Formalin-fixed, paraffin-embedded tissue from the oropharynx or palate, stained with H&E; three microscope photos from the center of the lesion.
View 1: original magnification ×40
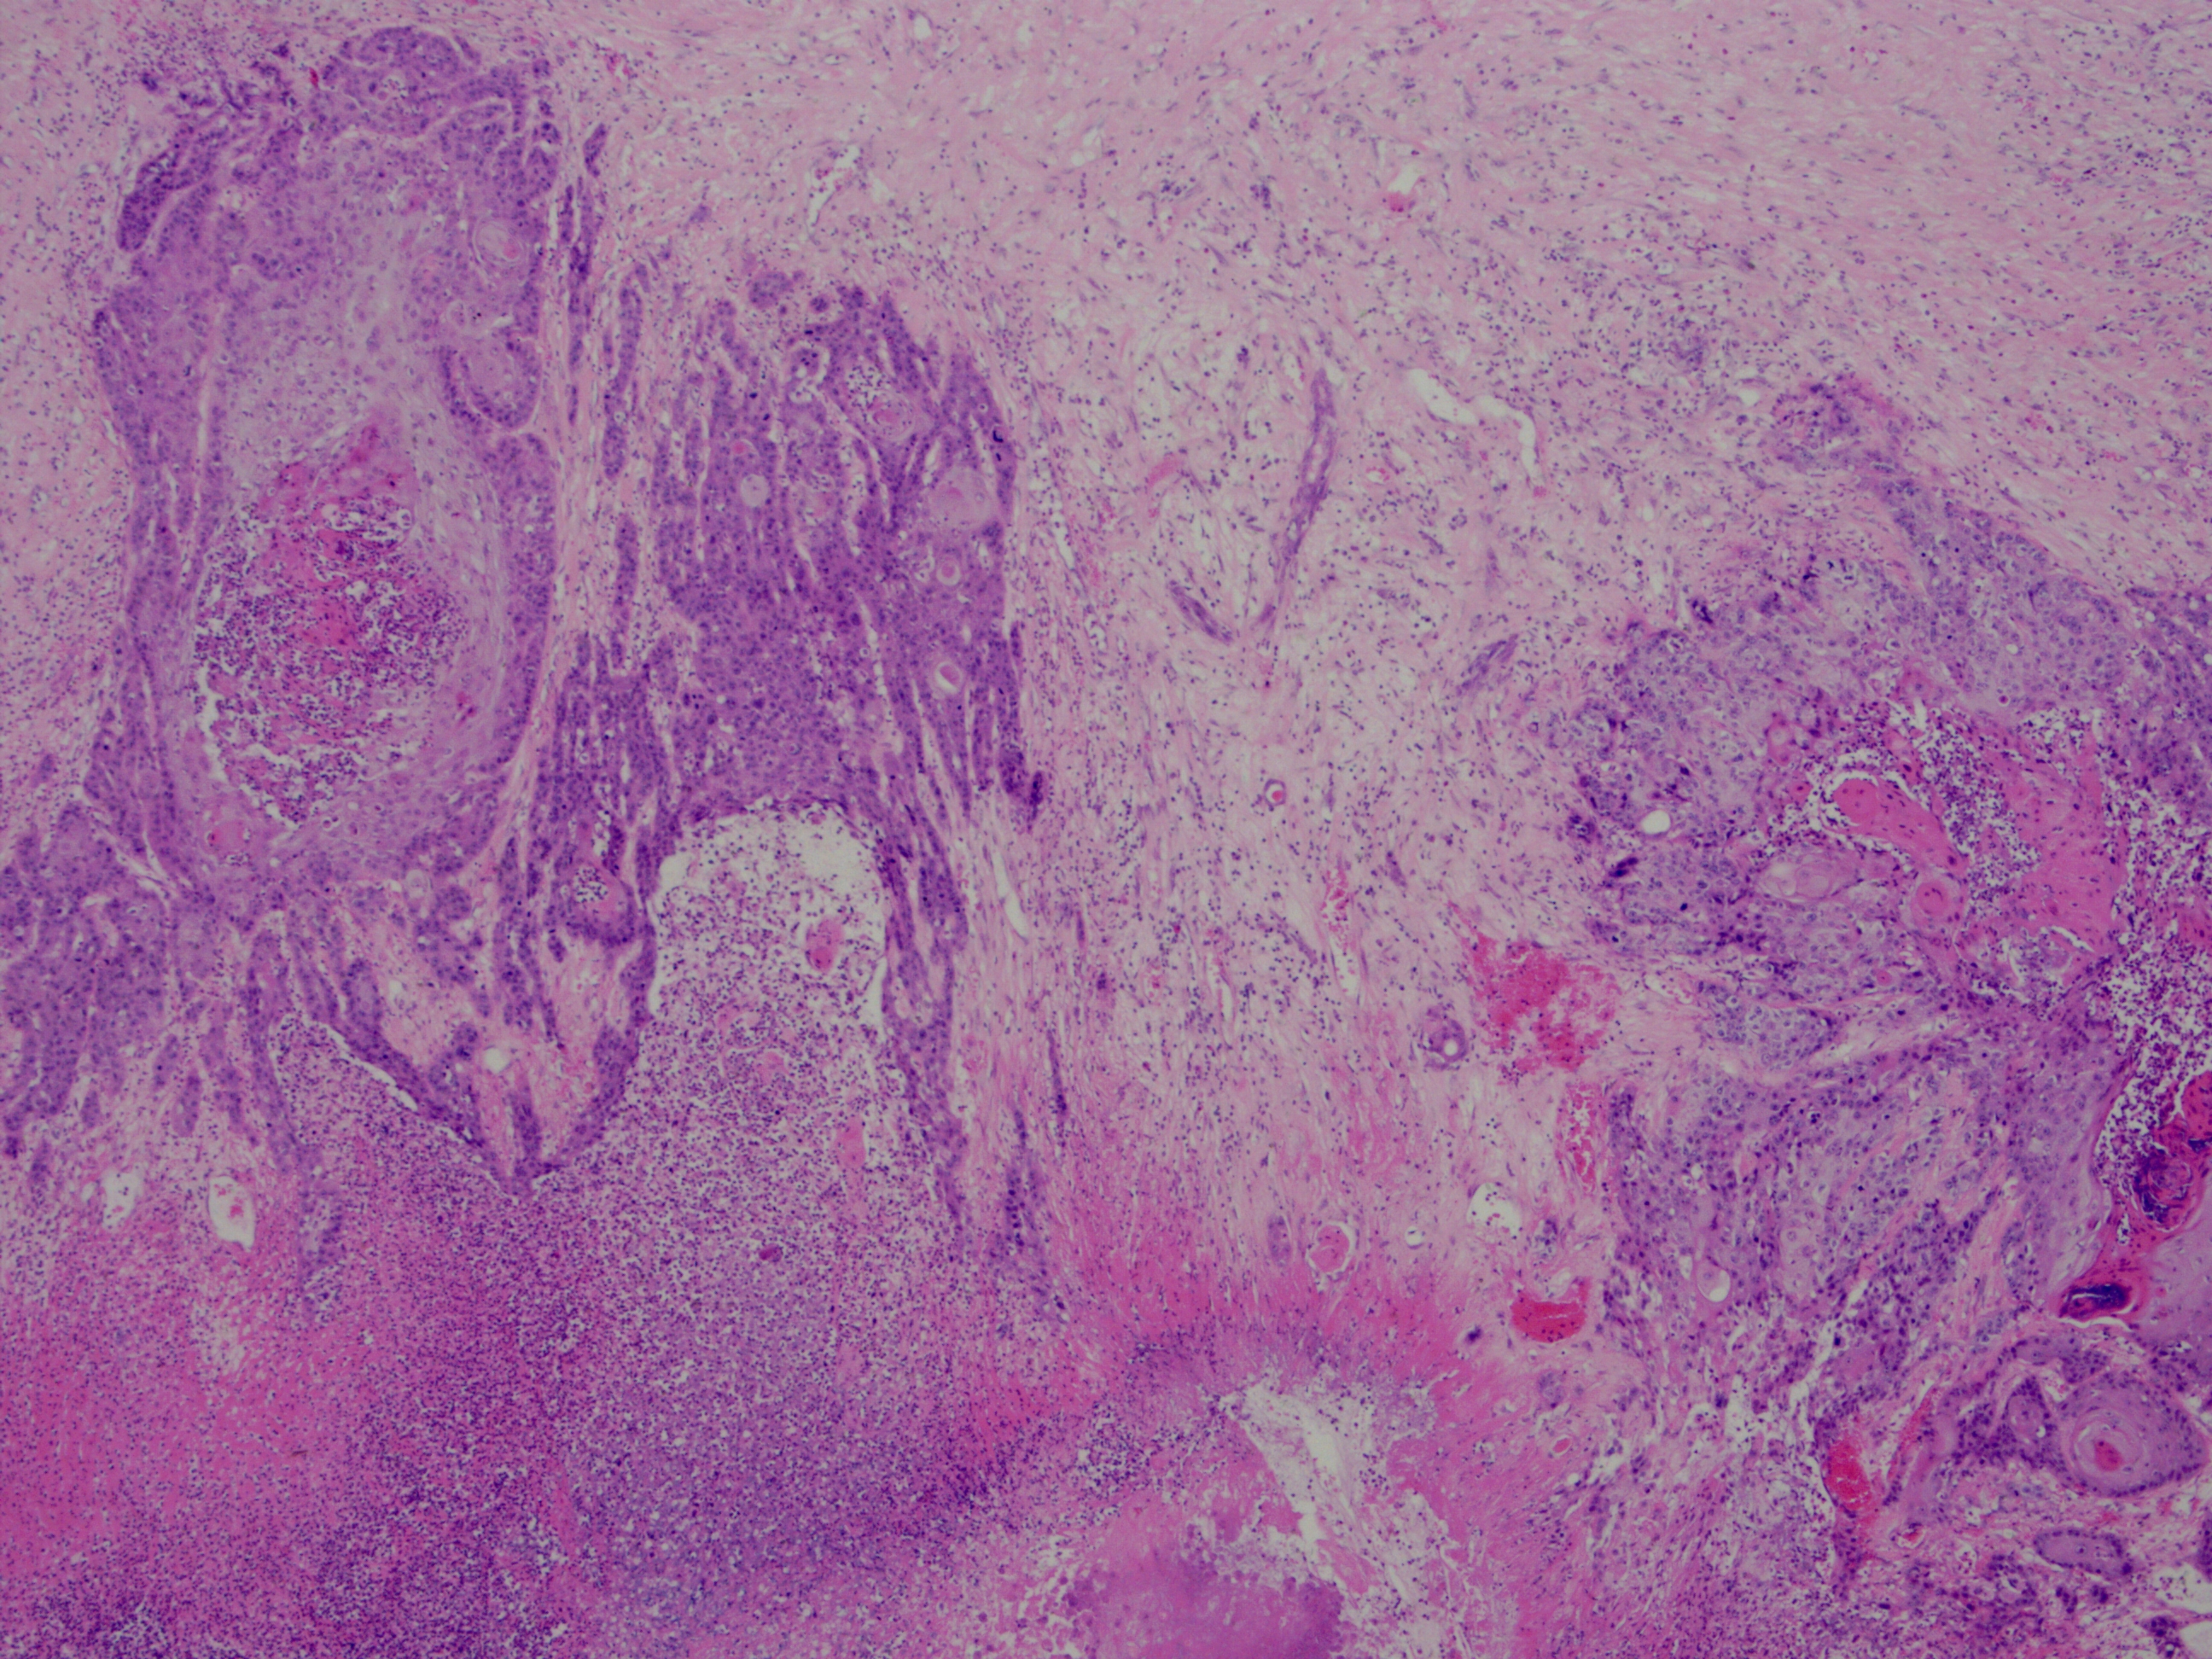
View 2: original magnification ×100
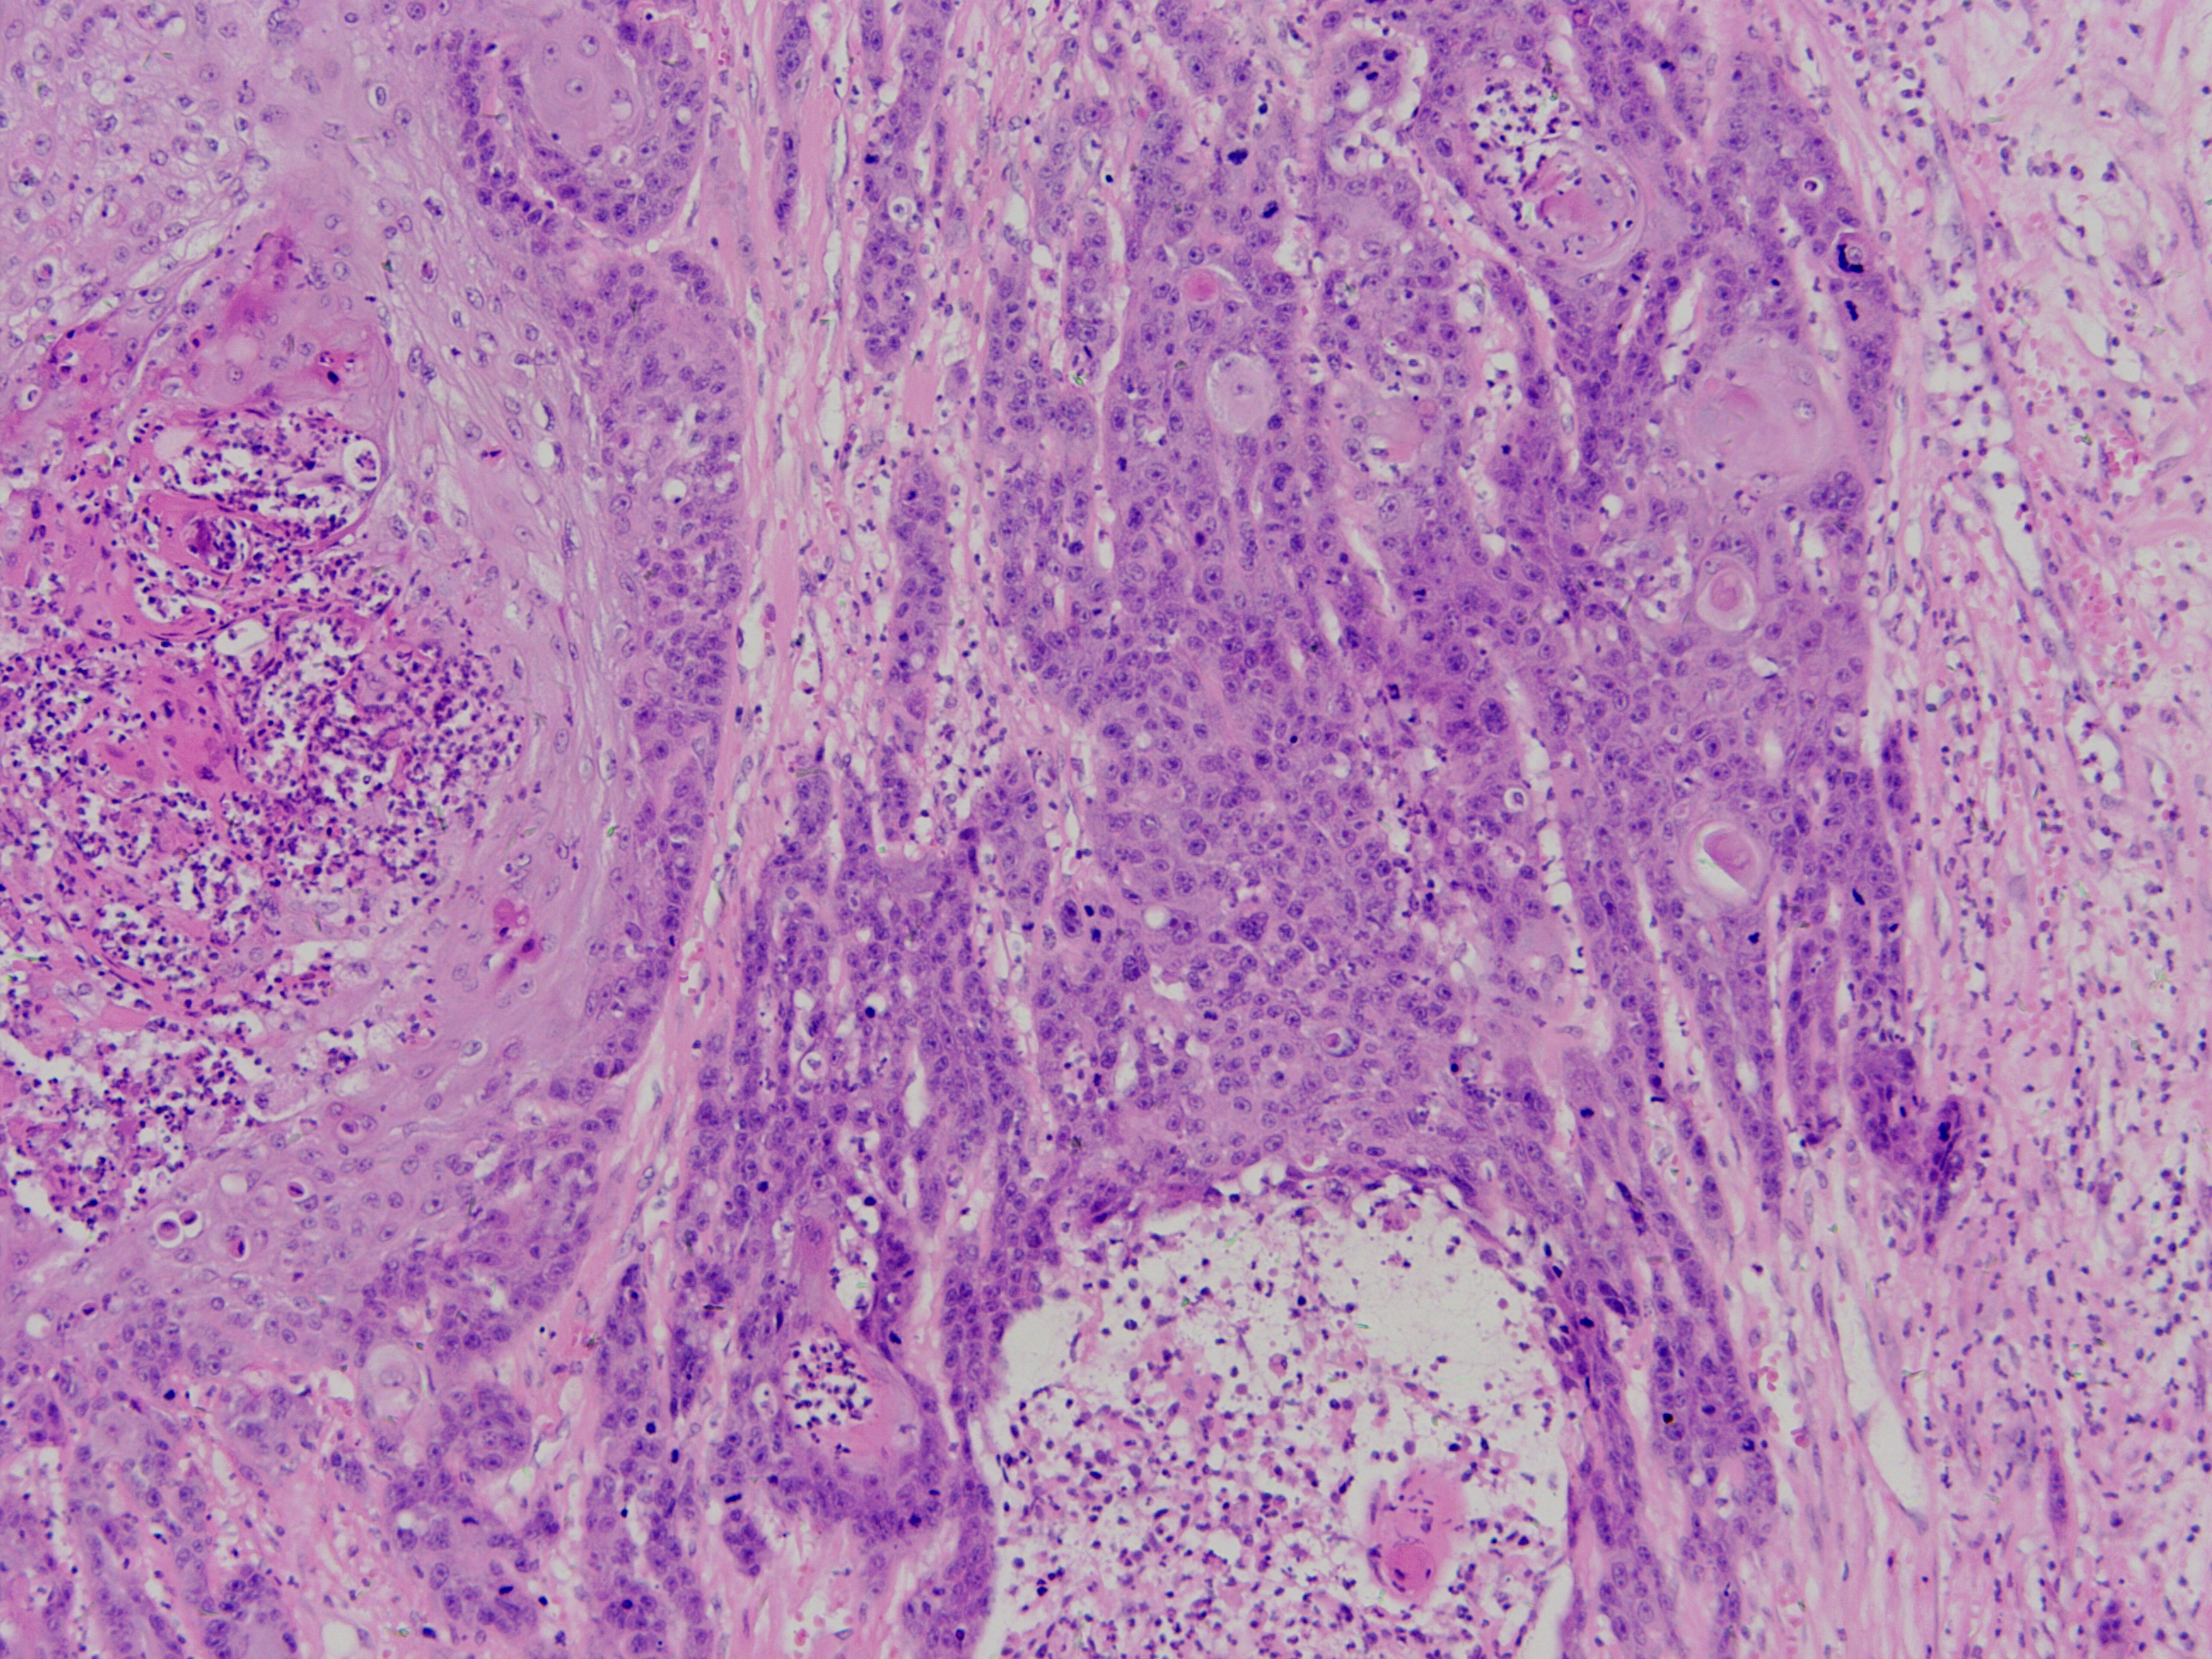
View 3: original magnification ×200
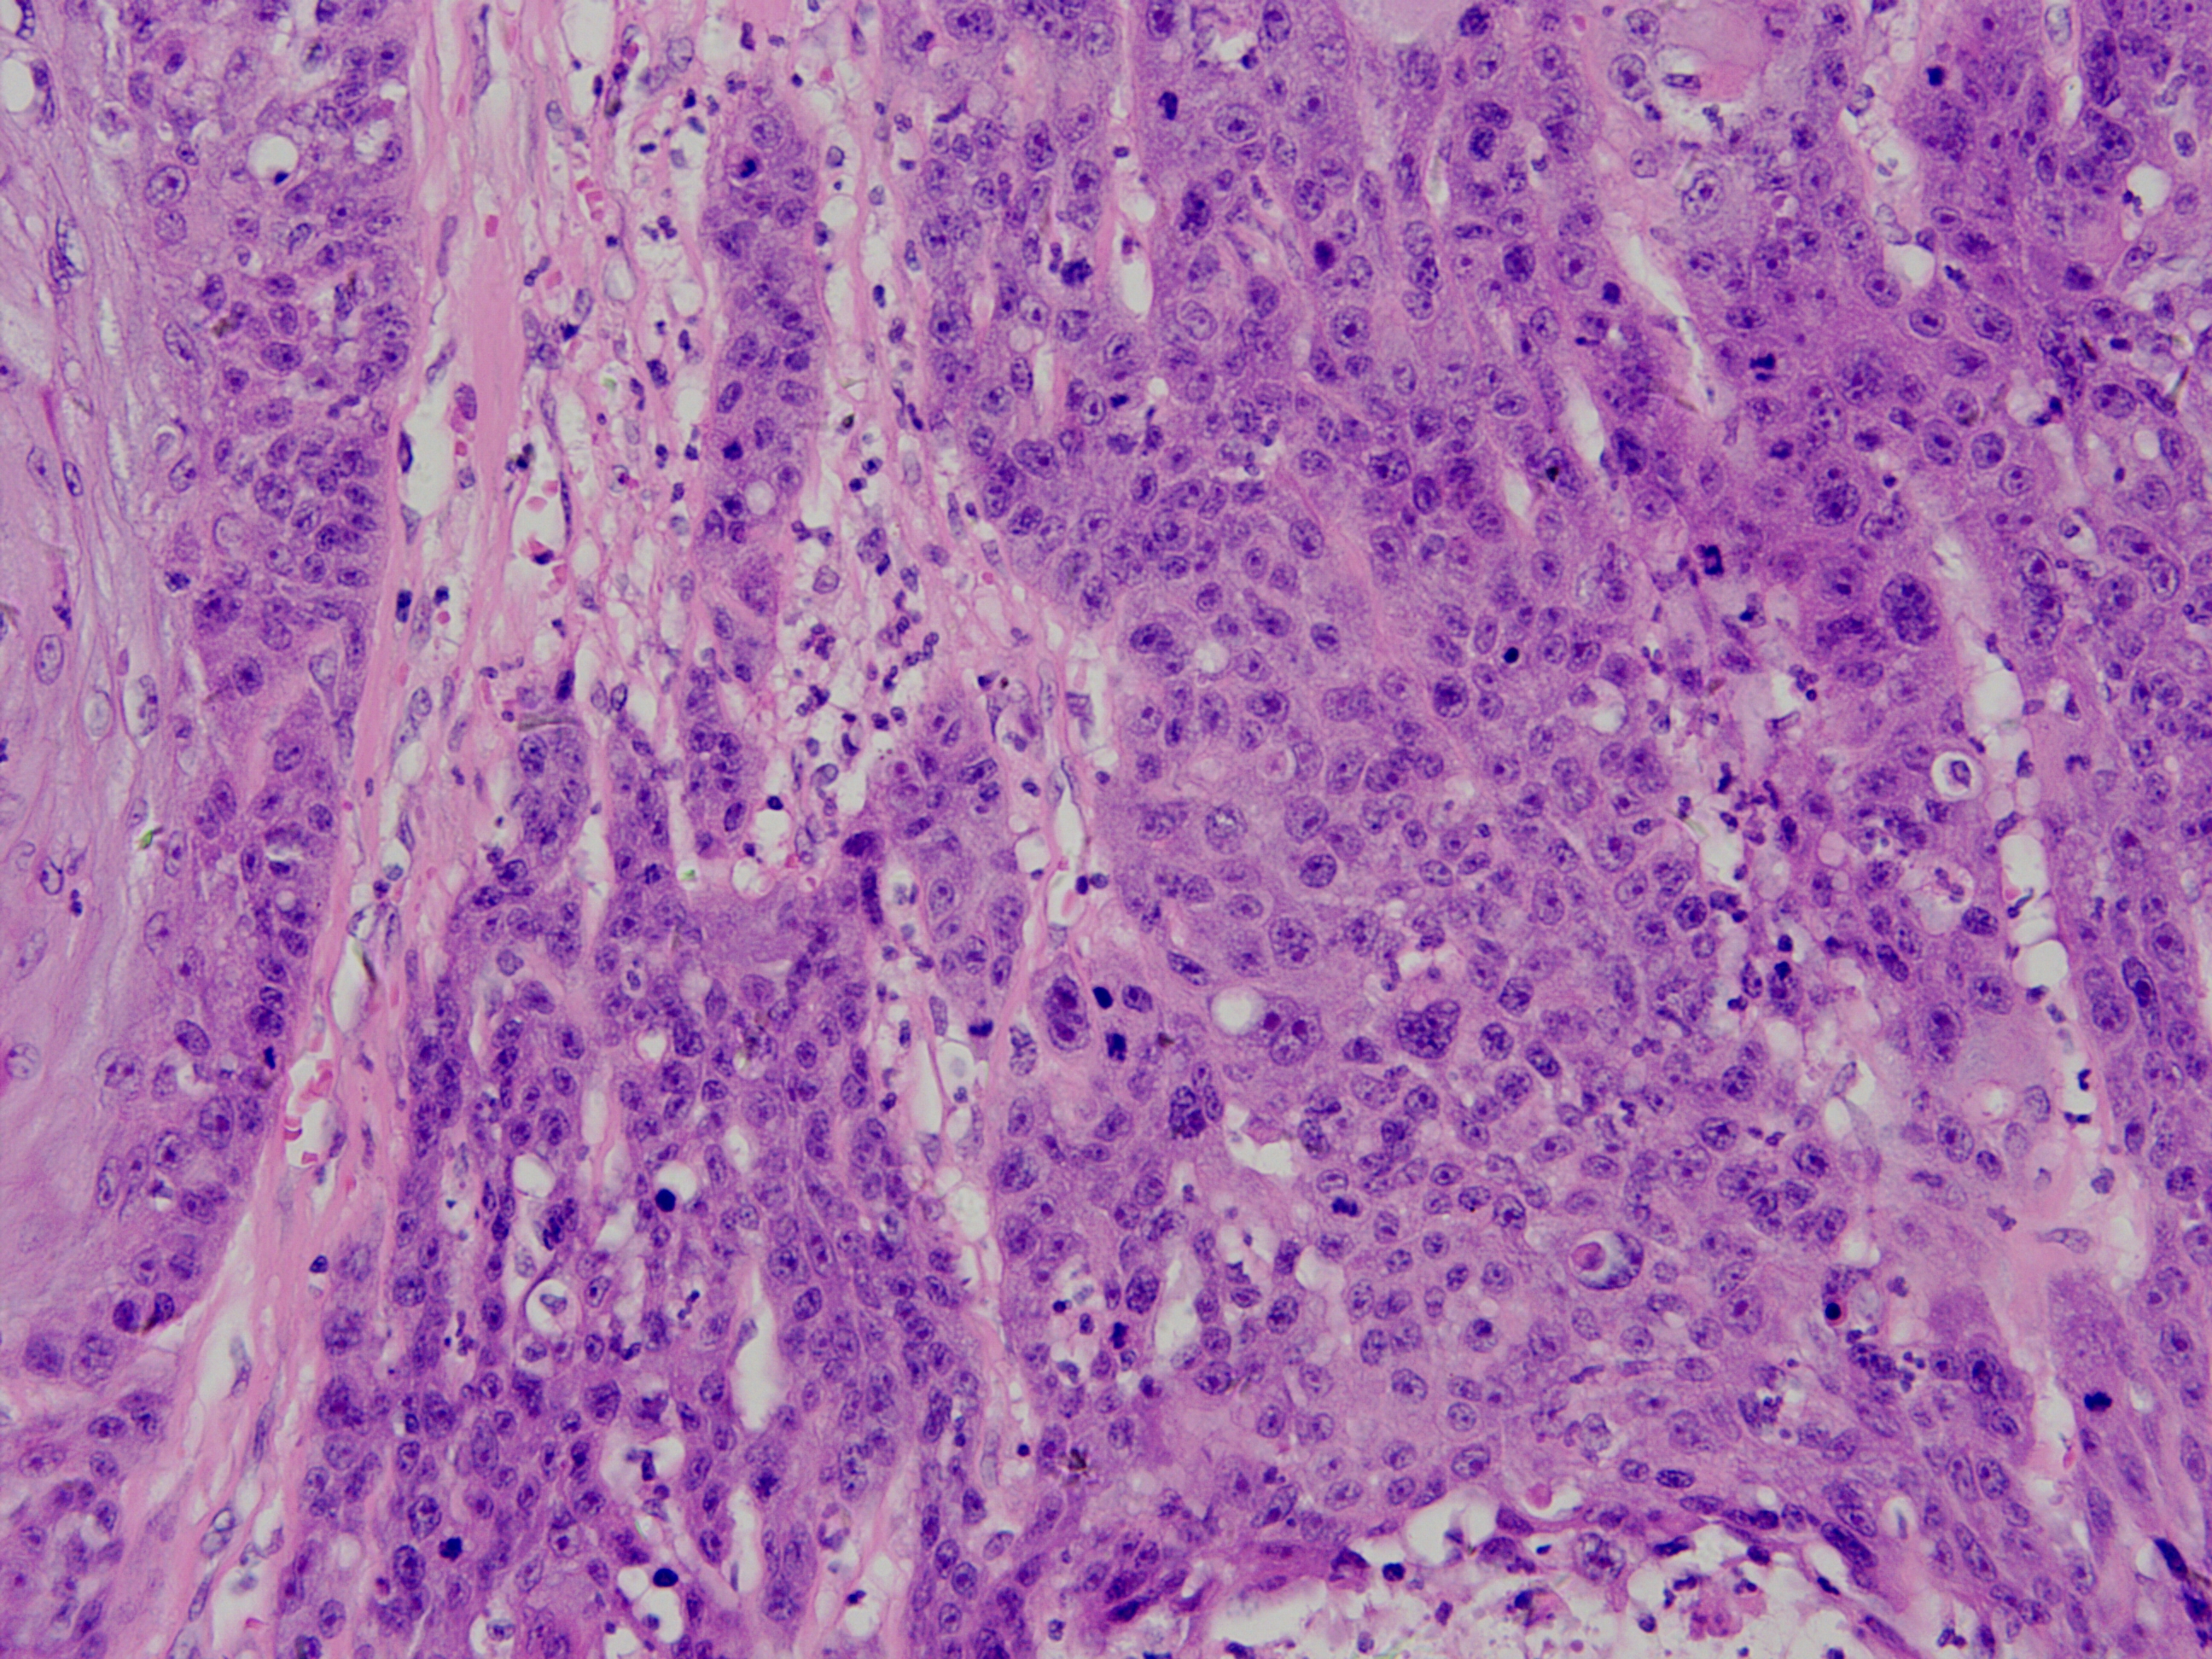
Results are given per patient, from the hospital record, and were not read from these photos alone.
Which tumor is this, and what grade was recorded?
Moderately differentiated squamous cell carcinoma.
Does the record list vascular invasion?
No, none was recorded.
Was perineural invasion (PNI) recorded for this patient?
Yes, this was recorded.
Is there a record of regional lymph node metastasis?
No.
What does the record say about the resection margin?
Negative.